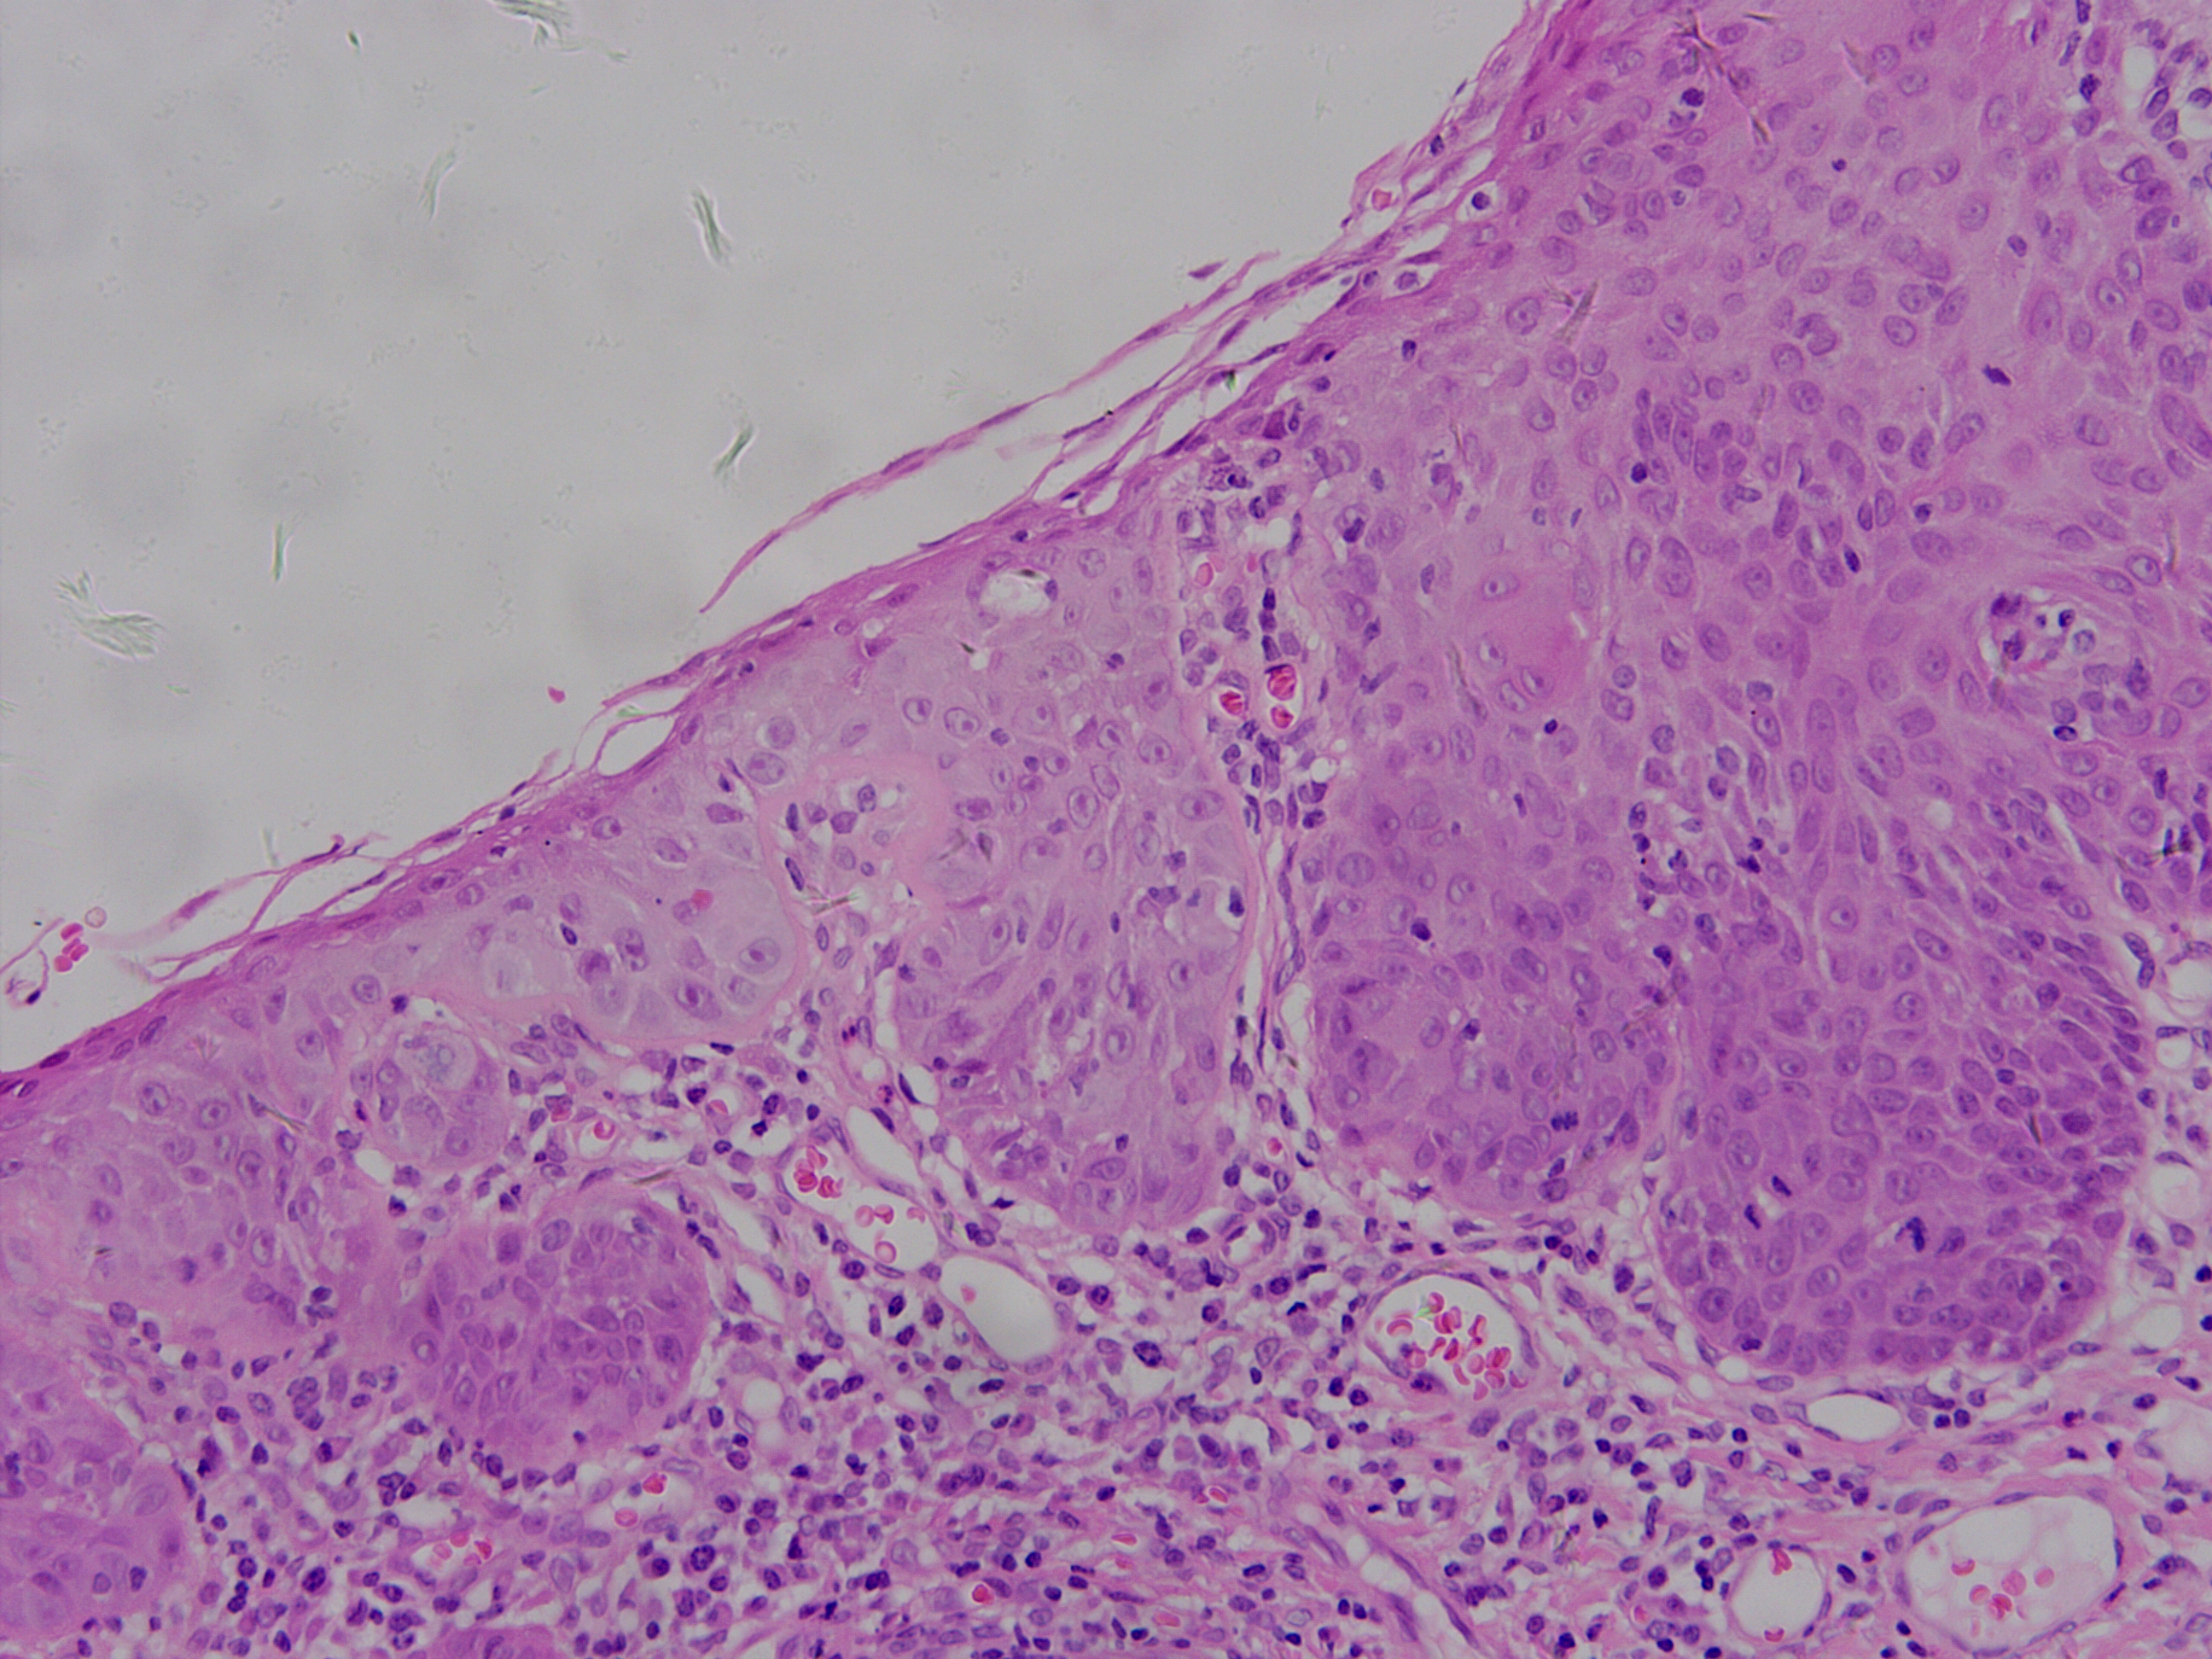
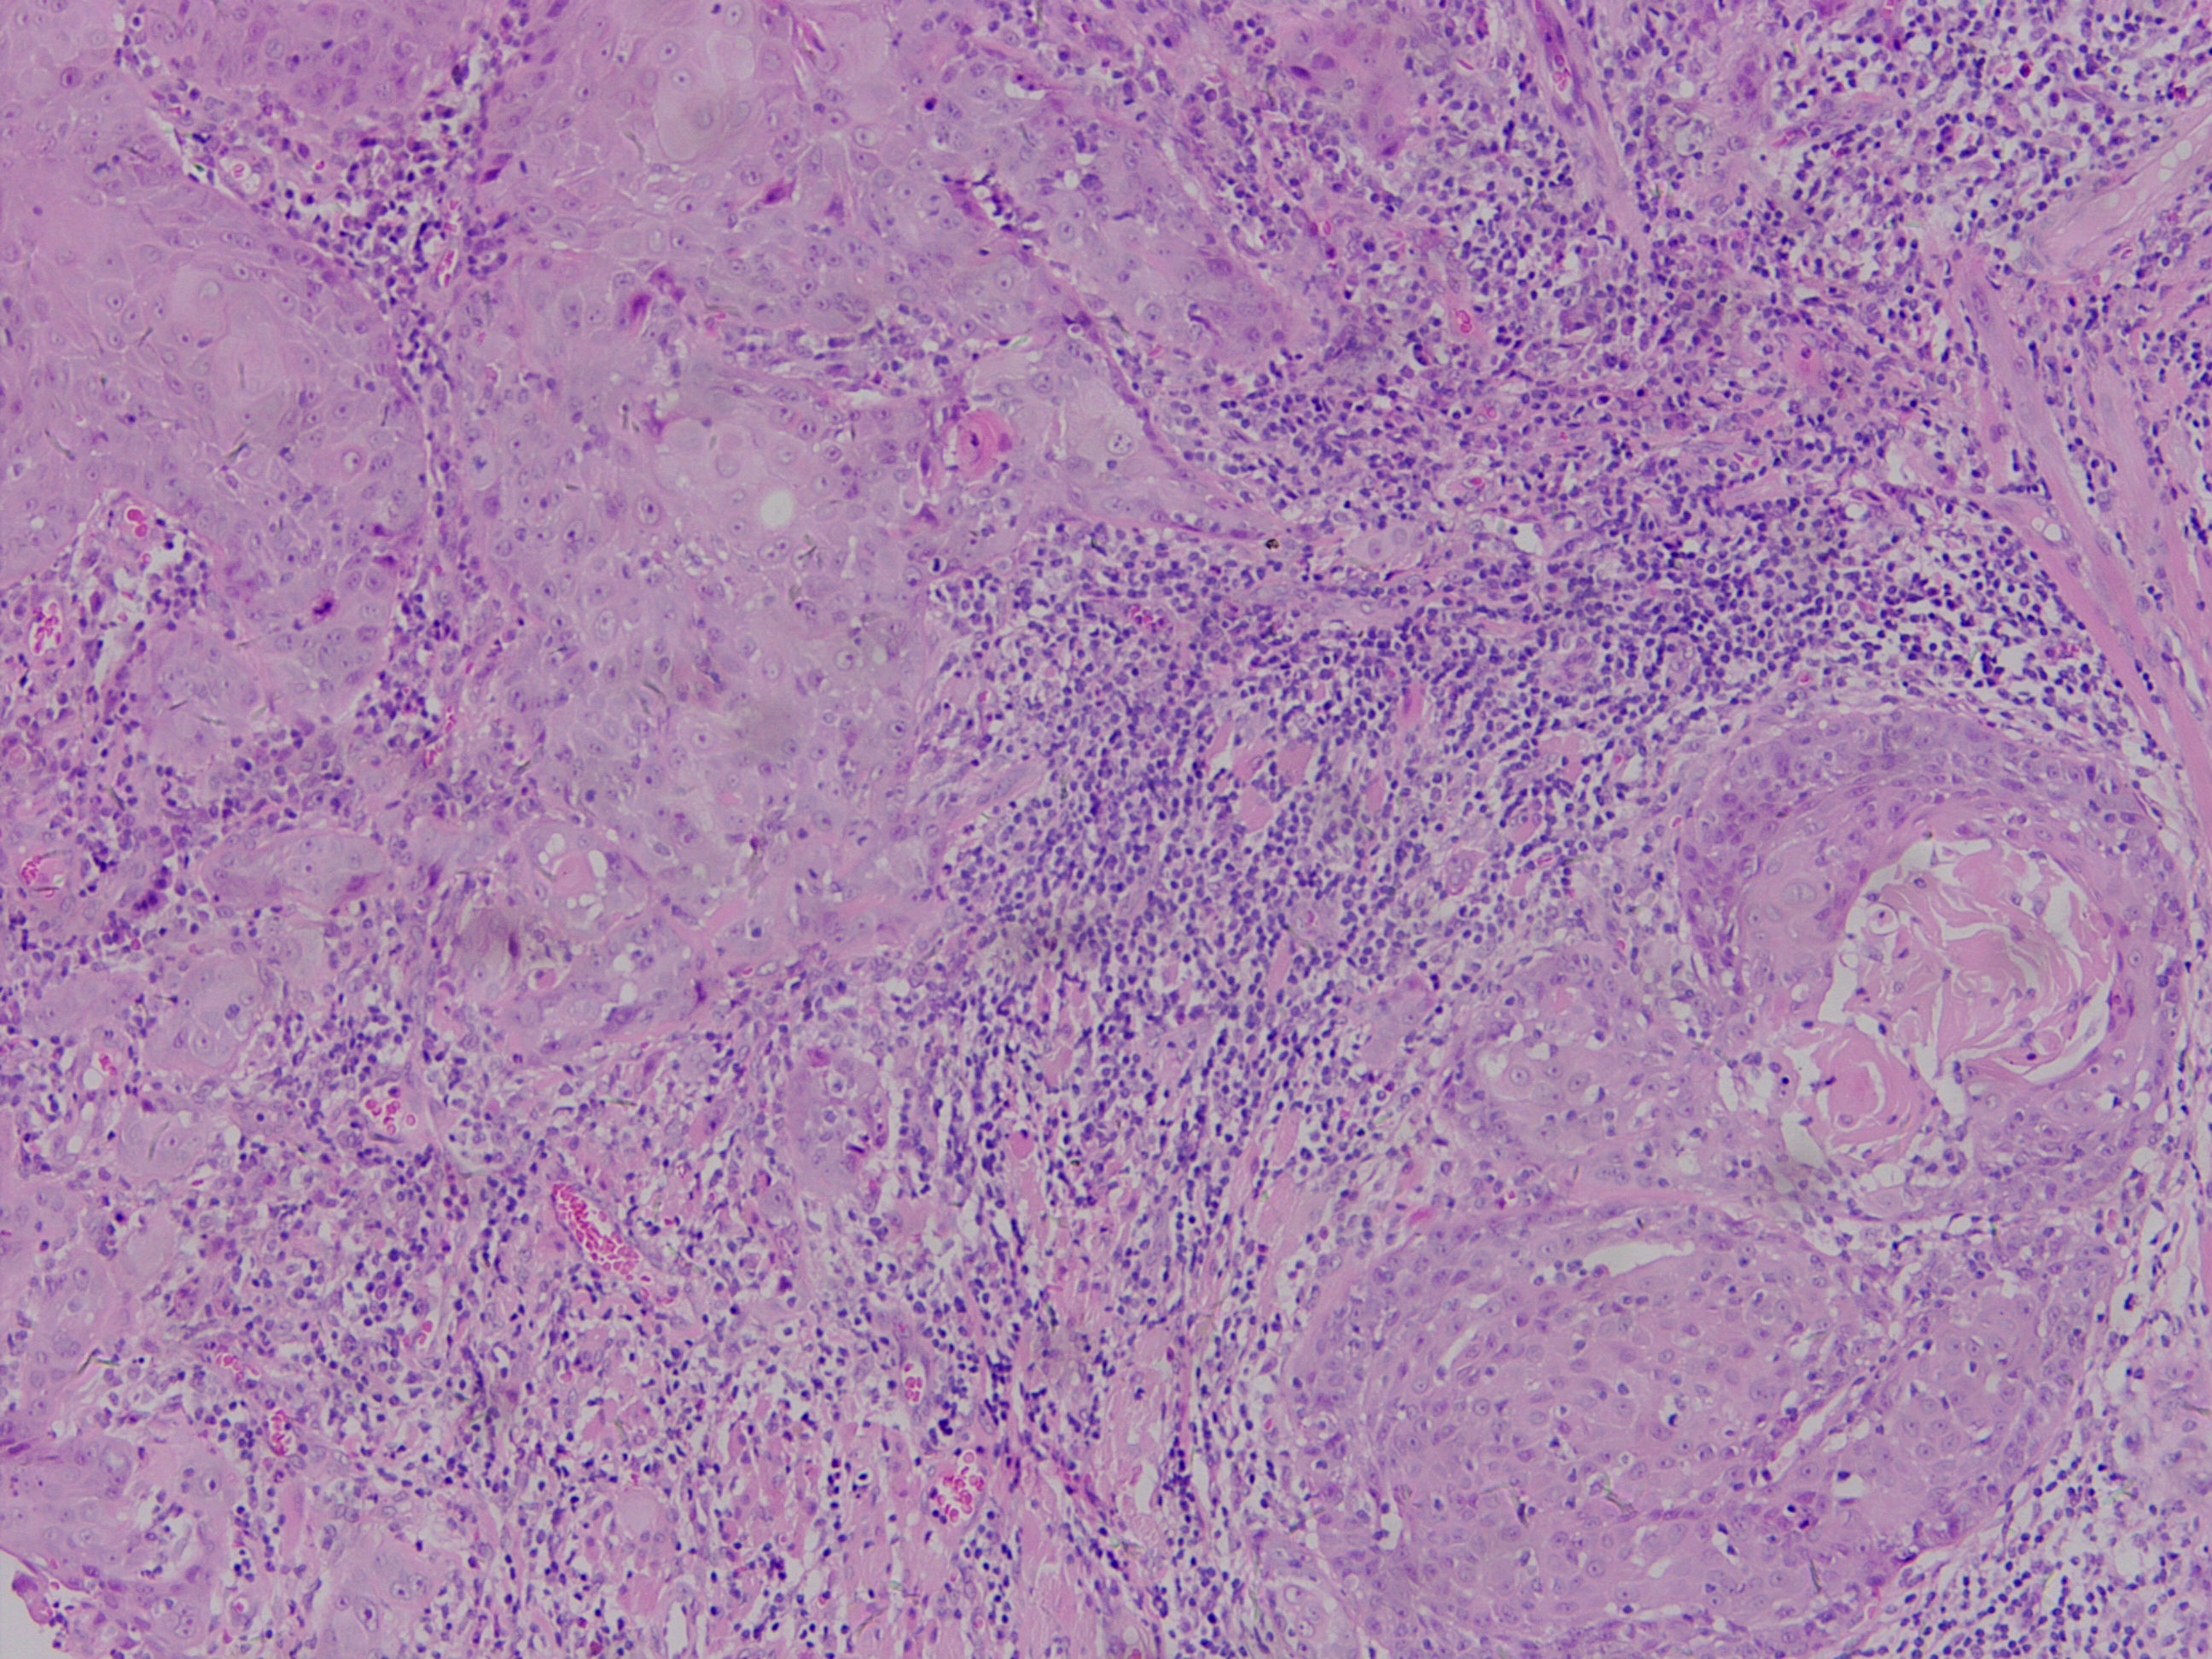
Image 2: H&E stain, 10x objective.
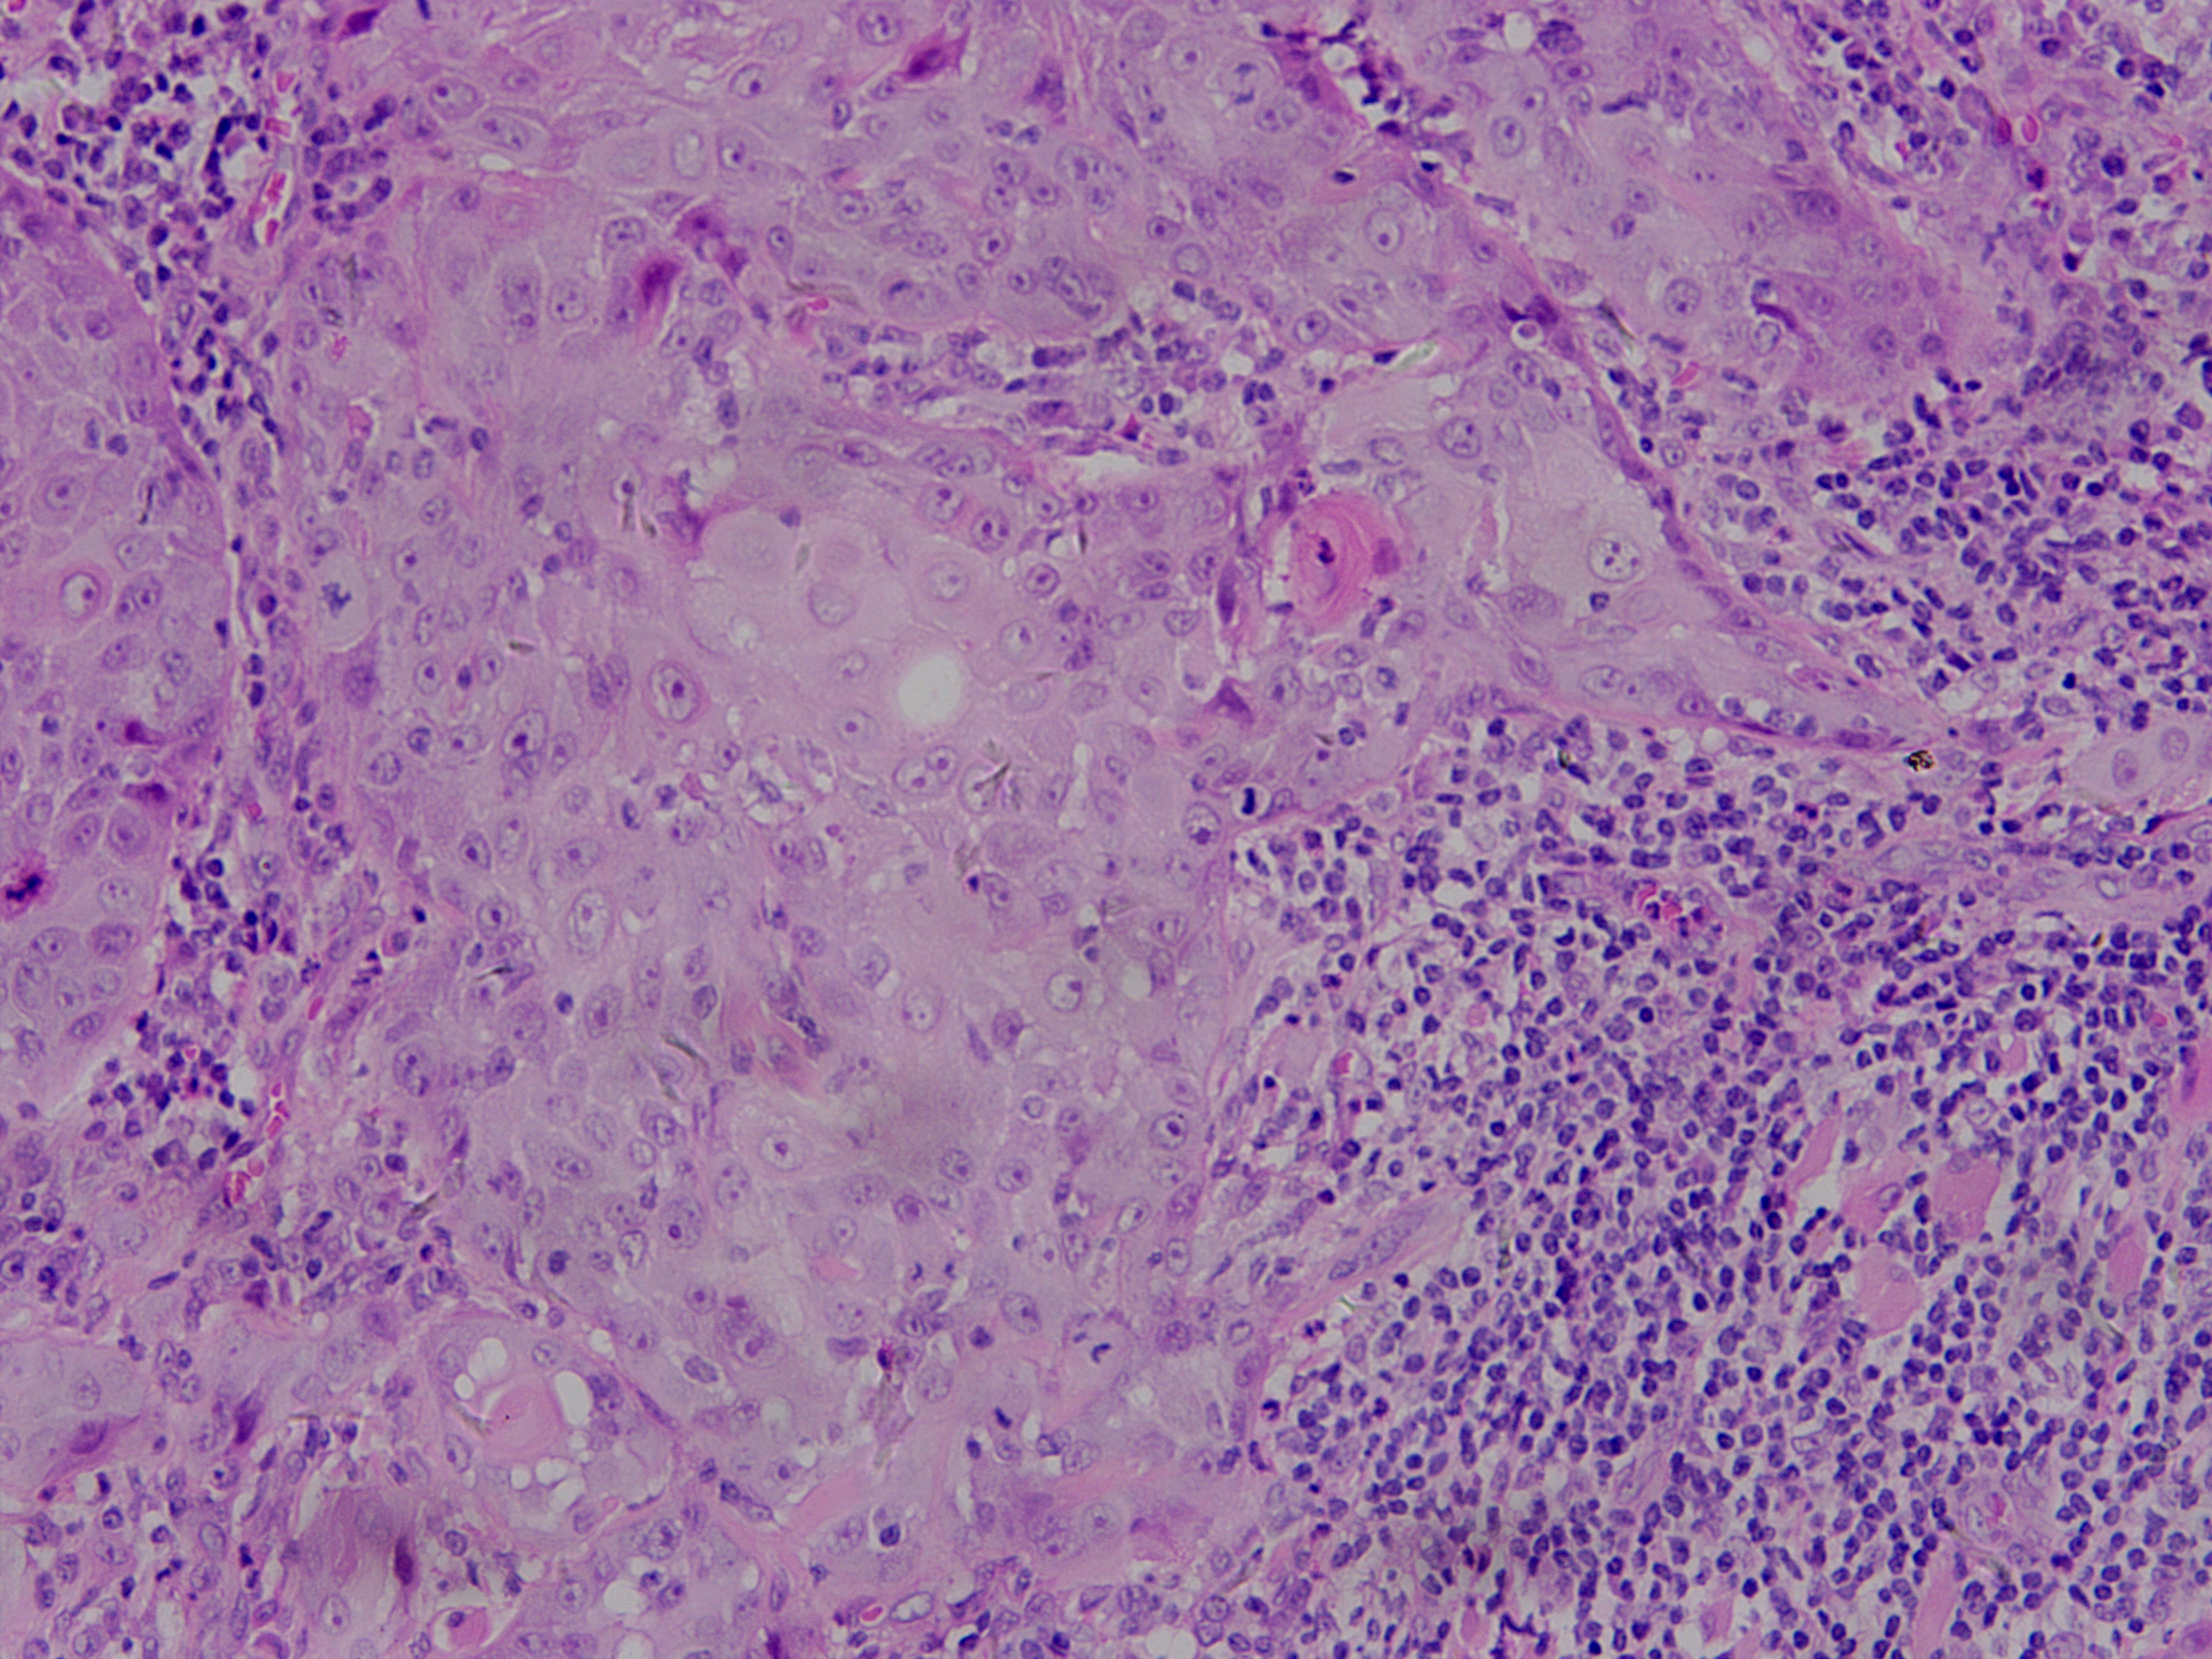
Image 3: H&E stain, 20x objective.
Light microscopy, hematoxylin and eosin stain, tissue from the tongue. In view is the central part of the tumor.
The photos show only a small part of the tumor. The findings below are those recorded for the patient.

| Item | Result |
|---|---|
| Diagnosis | oral squamous cell carcinoma |
| Tumor differentiation | well differentiated |
| Perineural invasion | none recorded |
| Vascular invasion | none recorded |
| Regional lymph node metastasis | yes |
| Resection margin | negative |